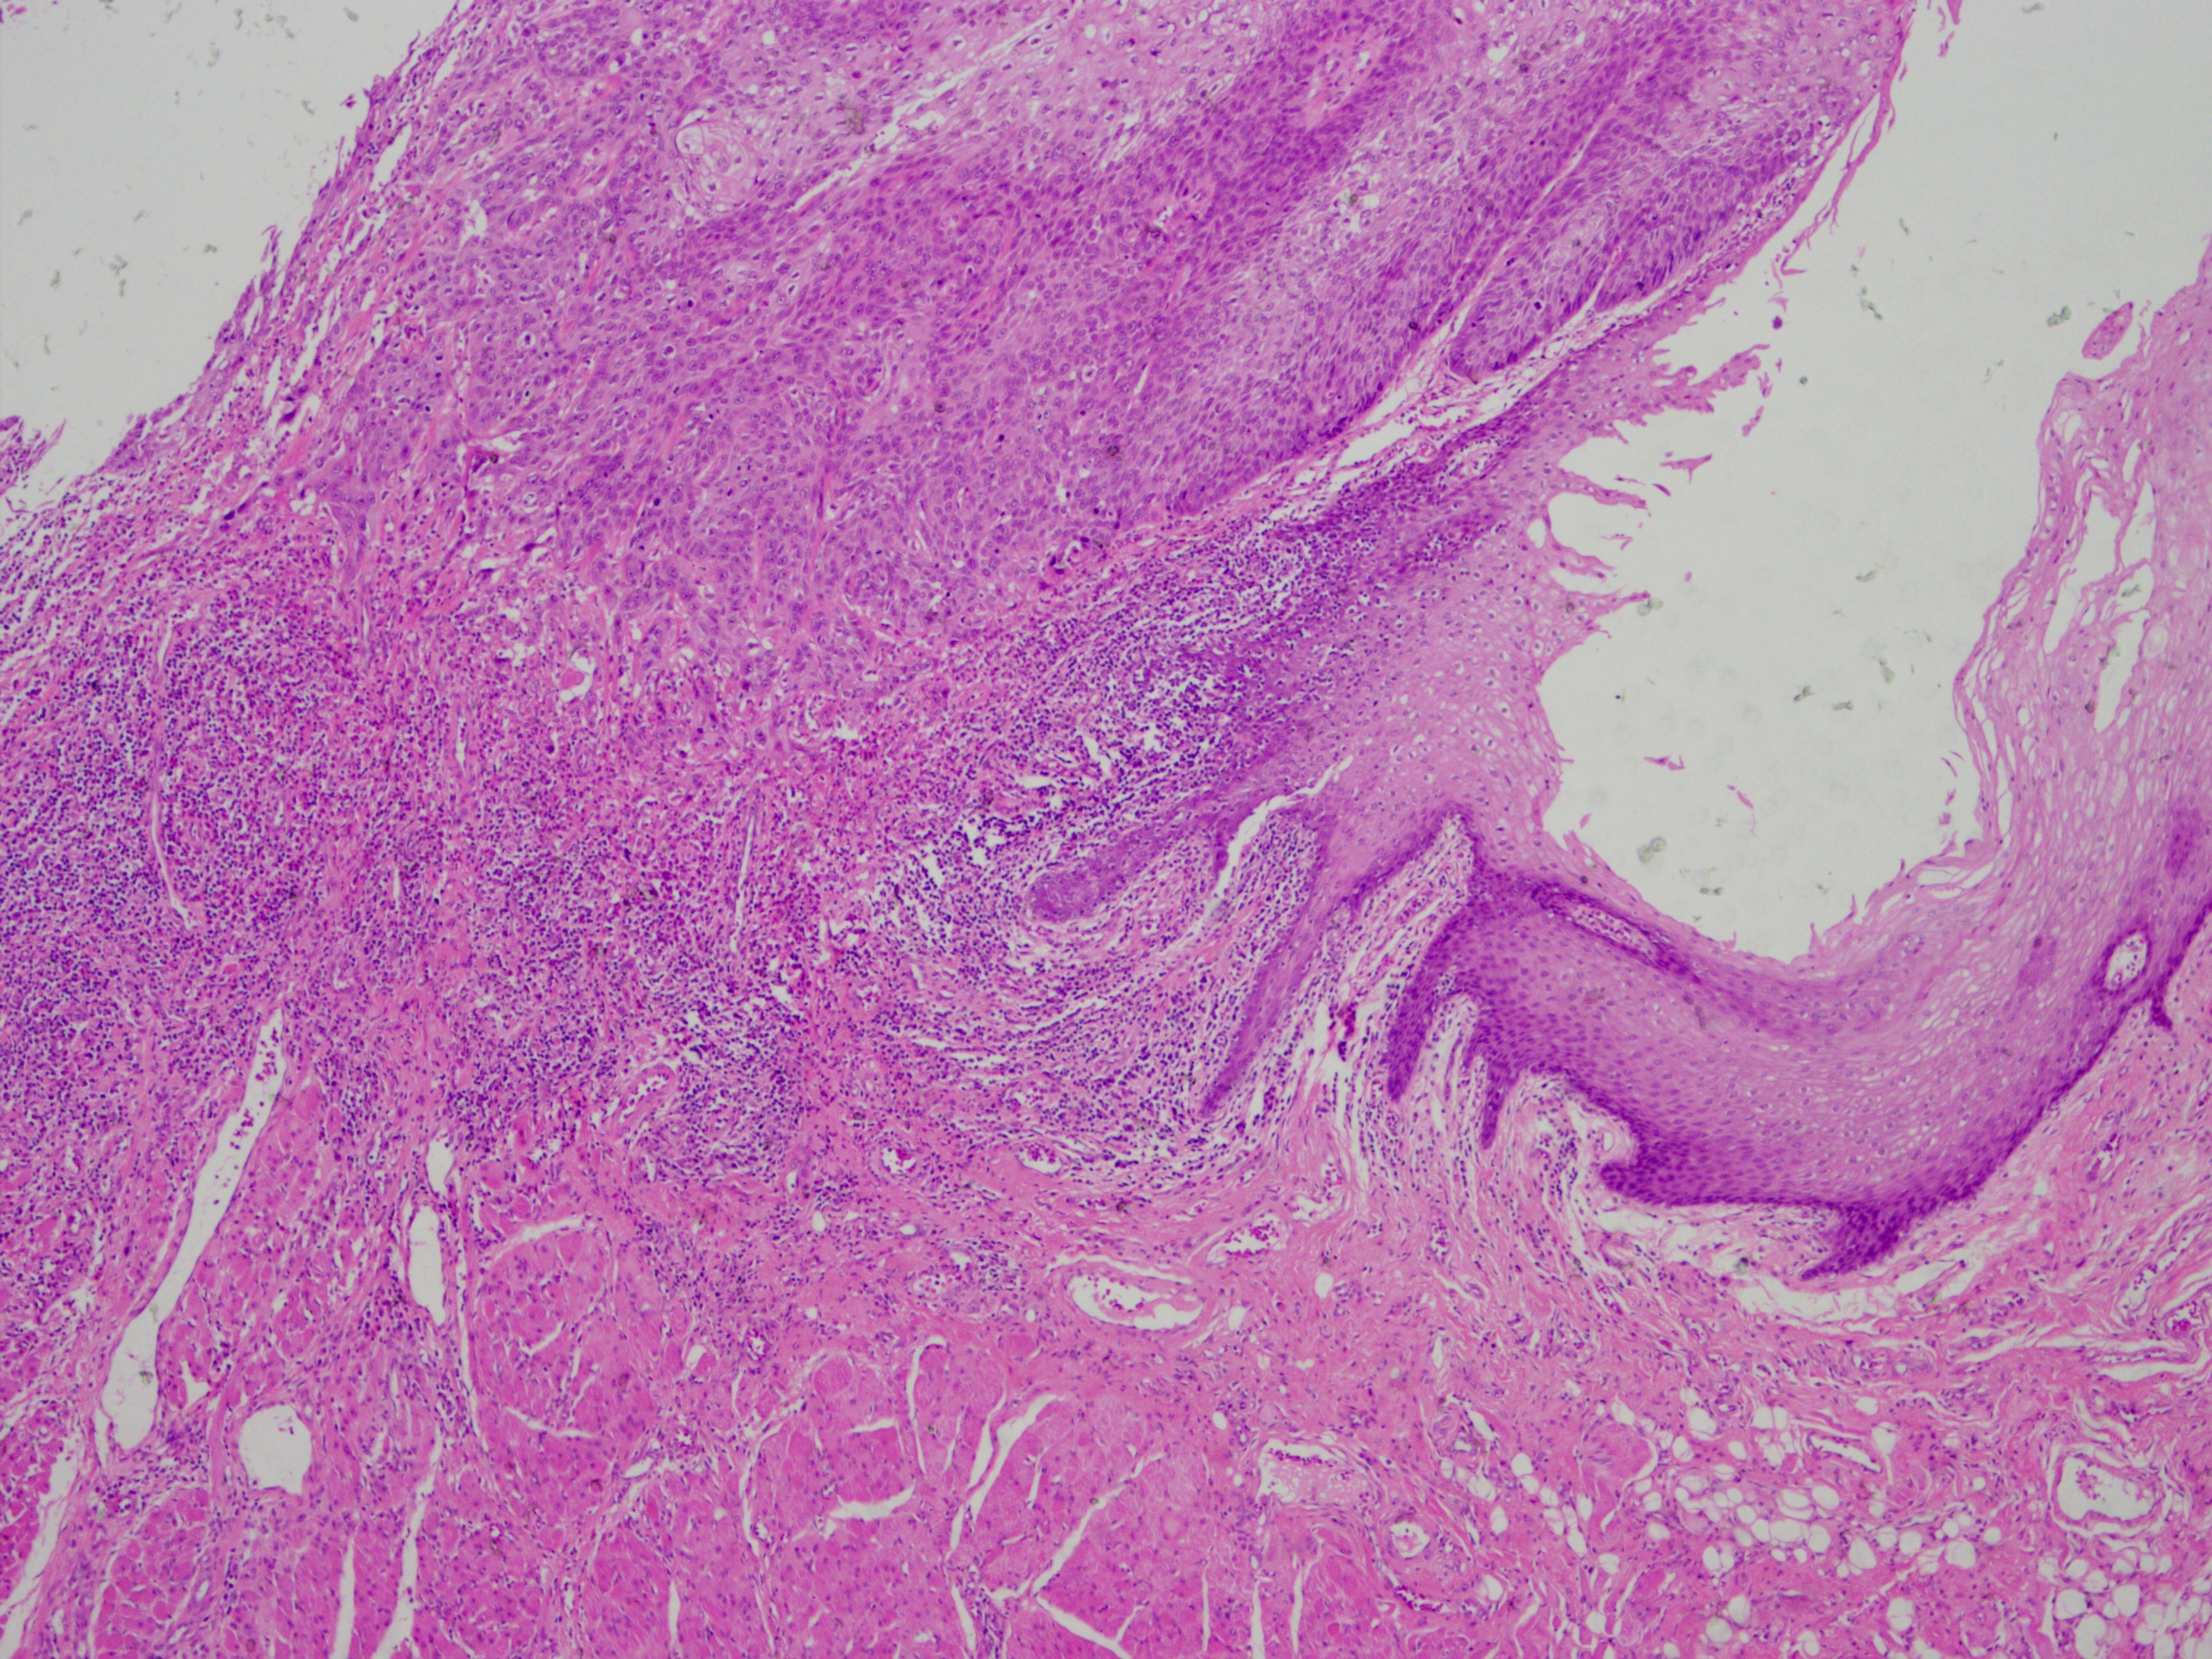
View 1: total magnification 40×.
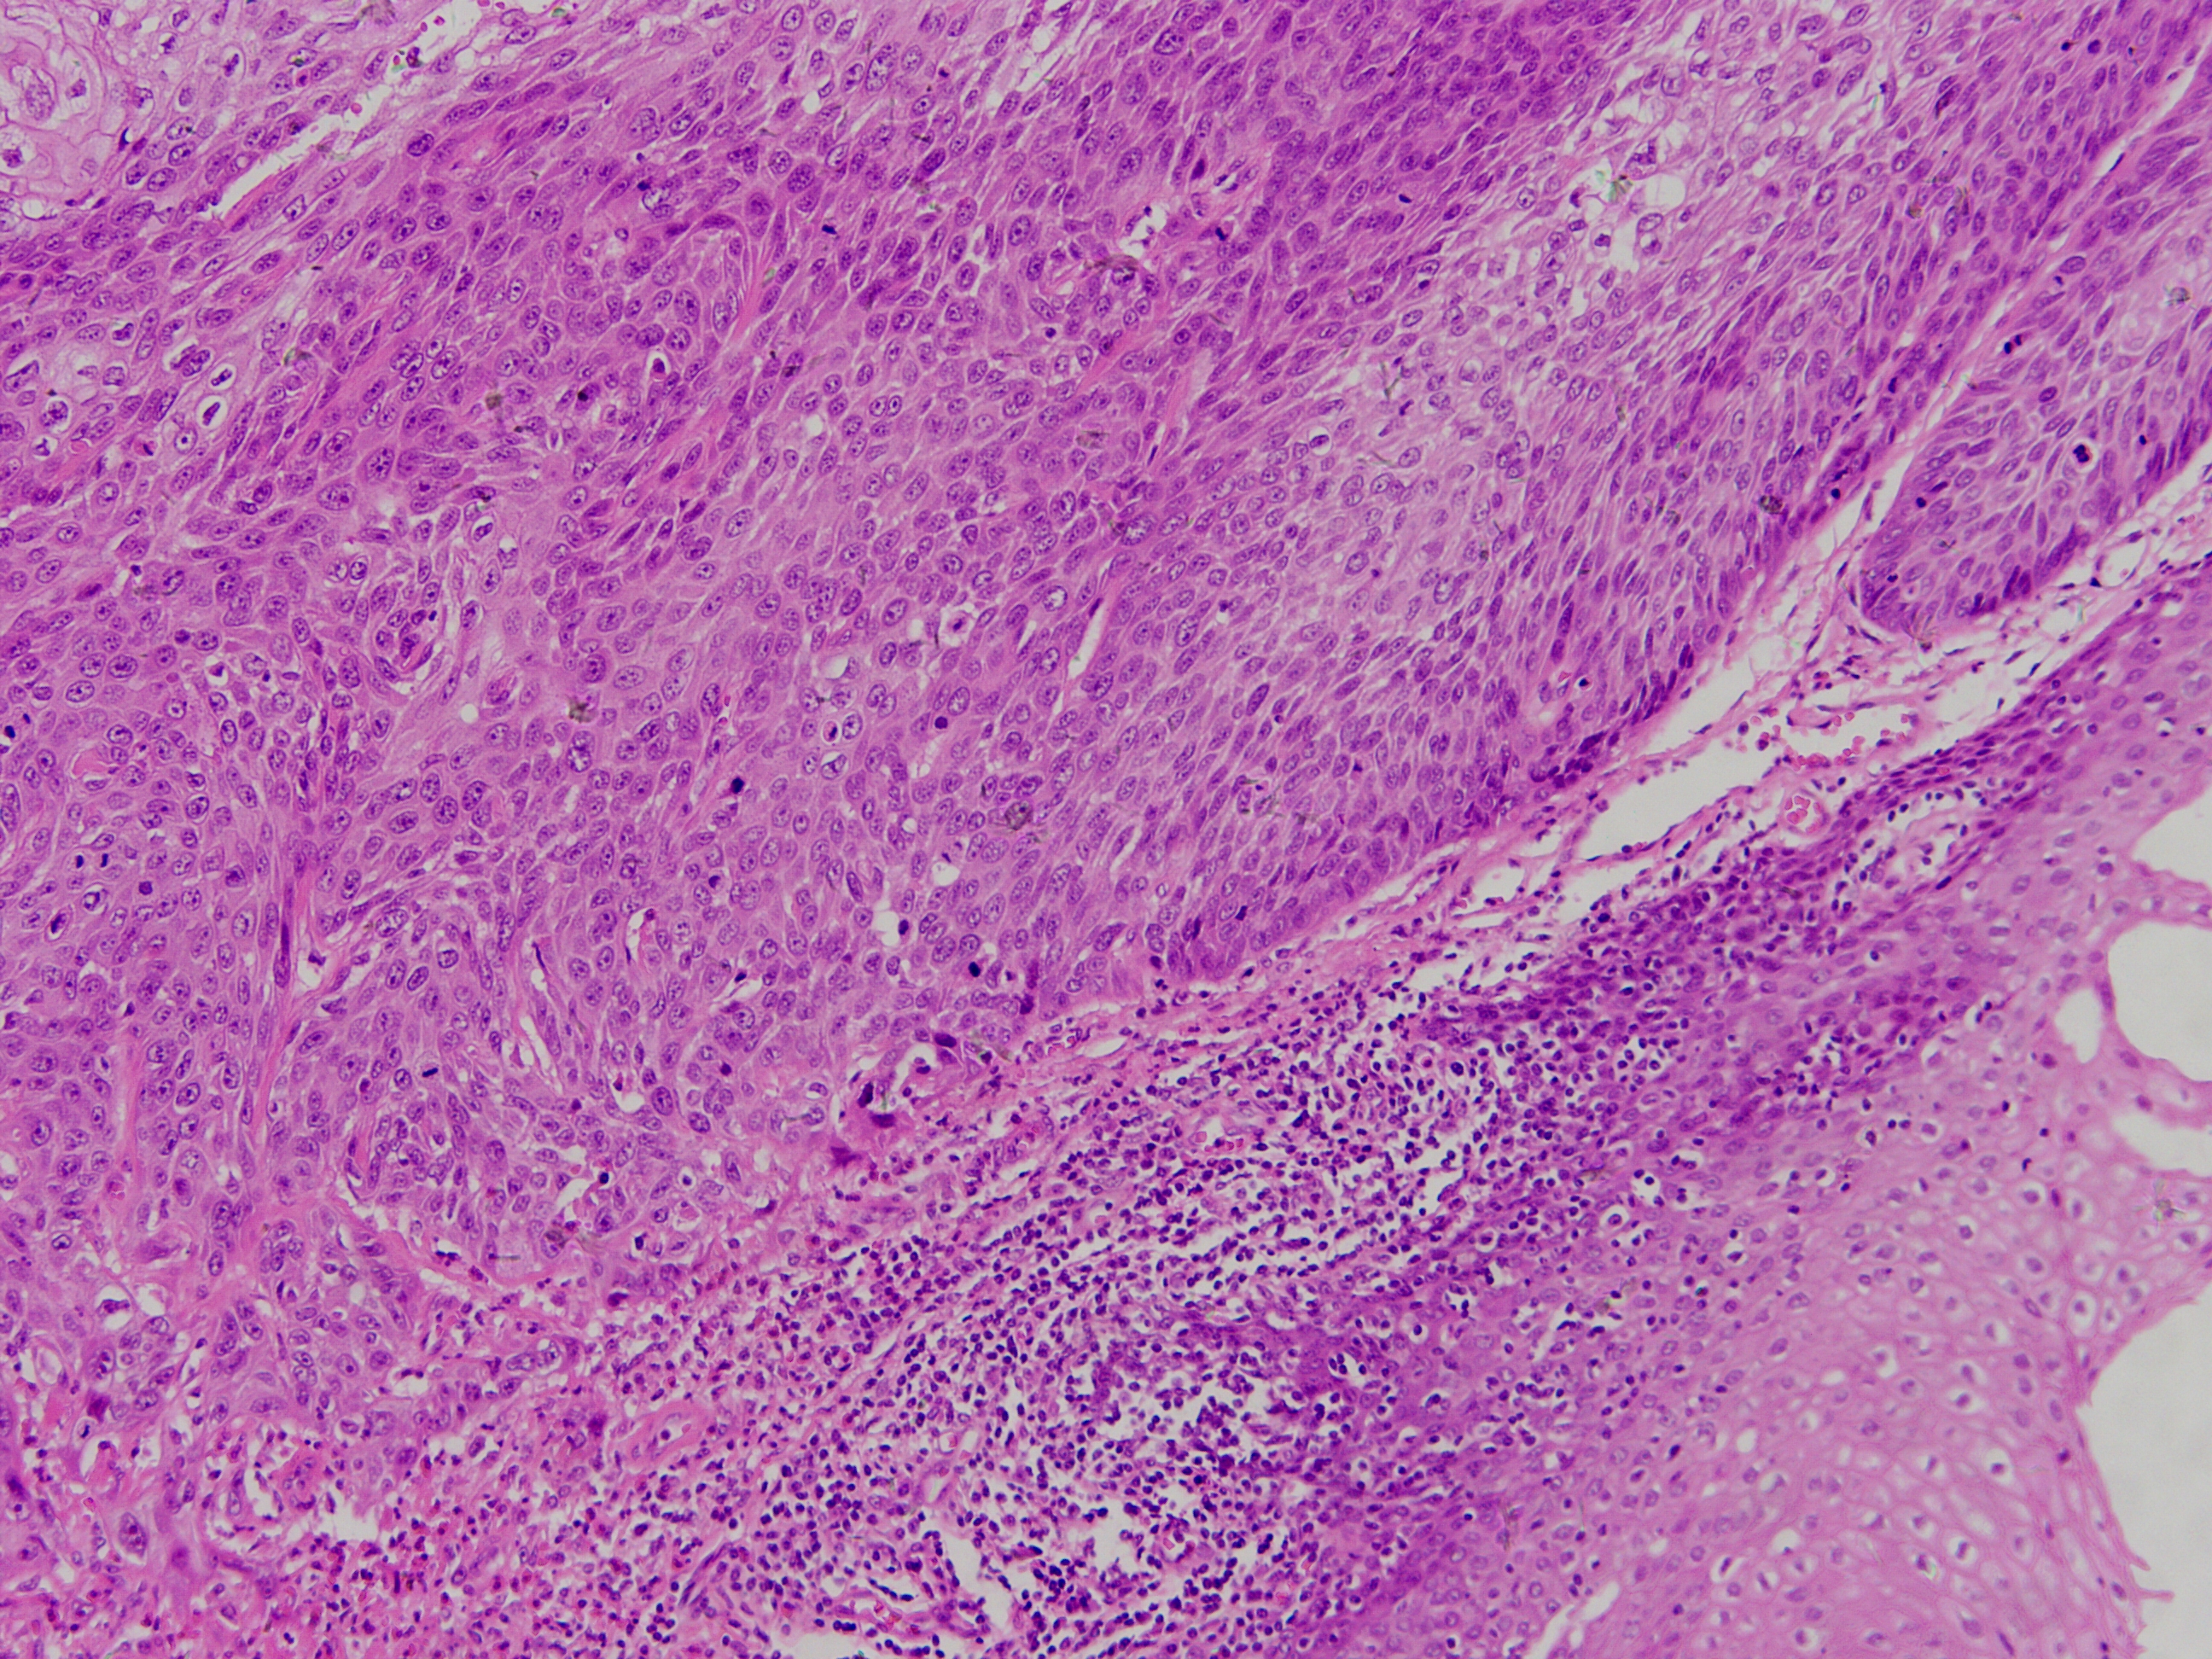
View 2: total magnification 100×.
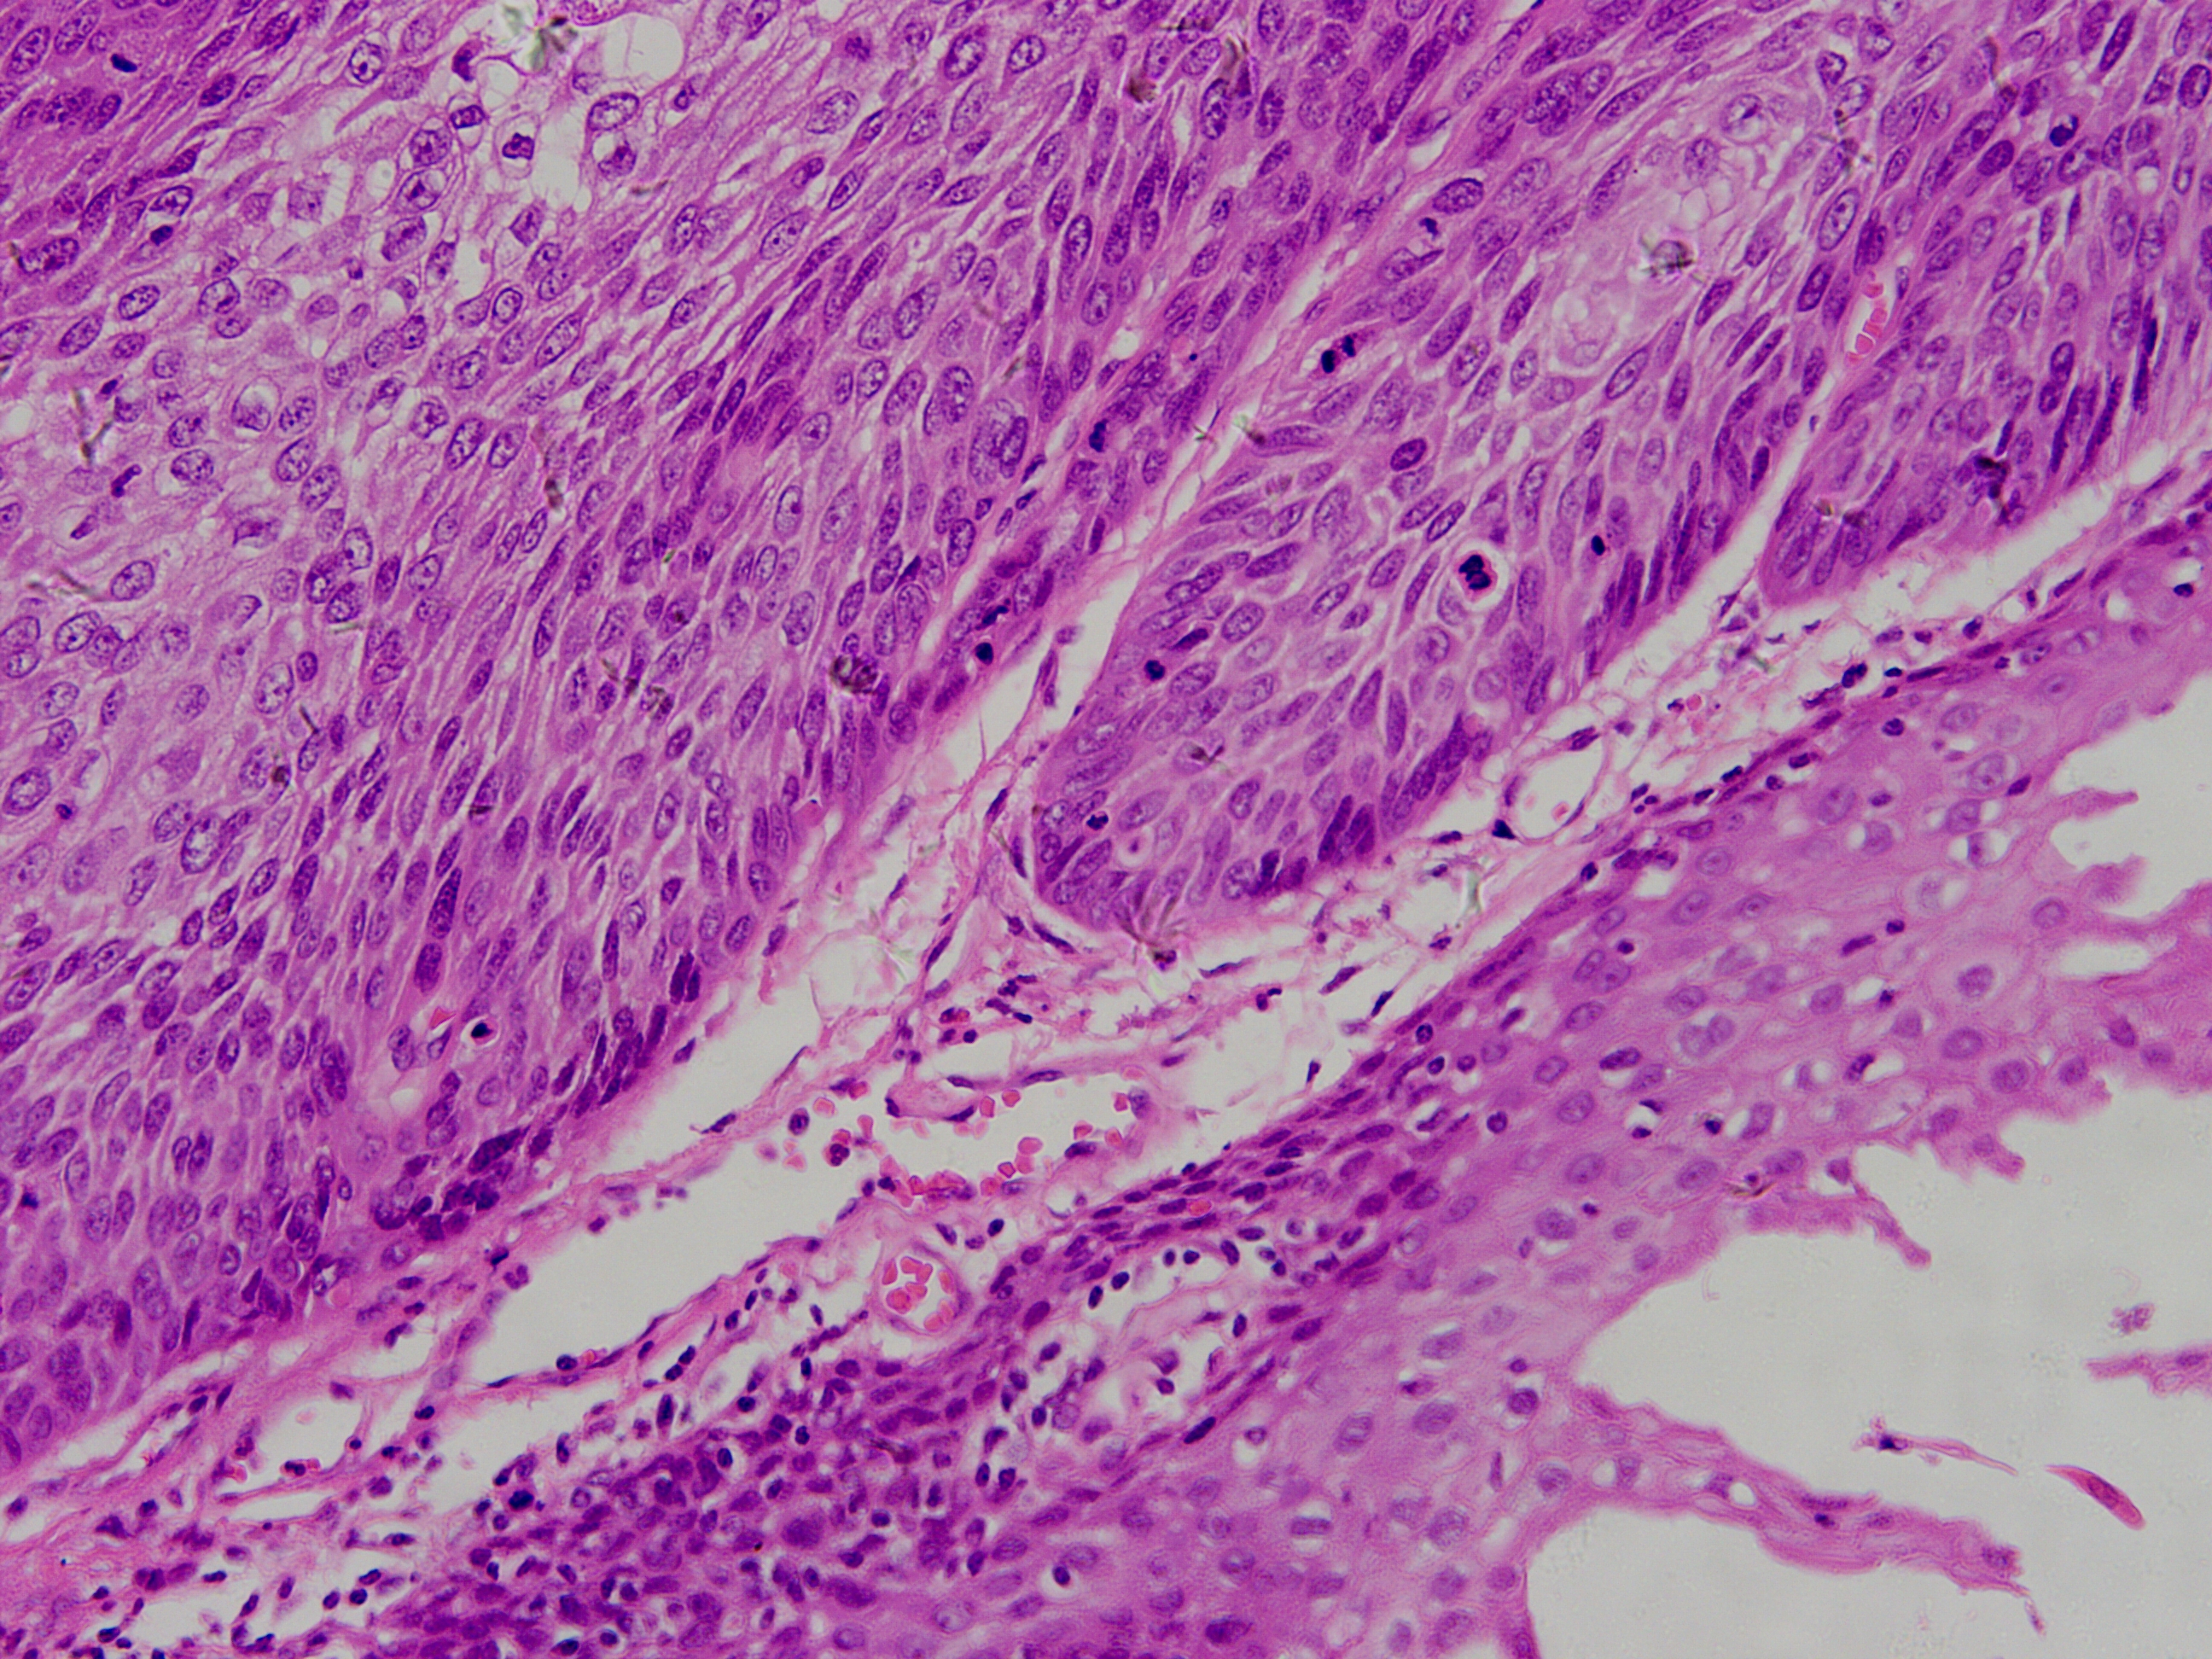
View 3: total magnification 200×.
Paraffin section from the gingiva or jaw, H&E: three microscope photos from the lesion.
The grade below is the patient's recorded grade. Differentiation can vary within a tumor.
The patient's tumor was reported as moderately differentiated oral squamous cell carcinoma.